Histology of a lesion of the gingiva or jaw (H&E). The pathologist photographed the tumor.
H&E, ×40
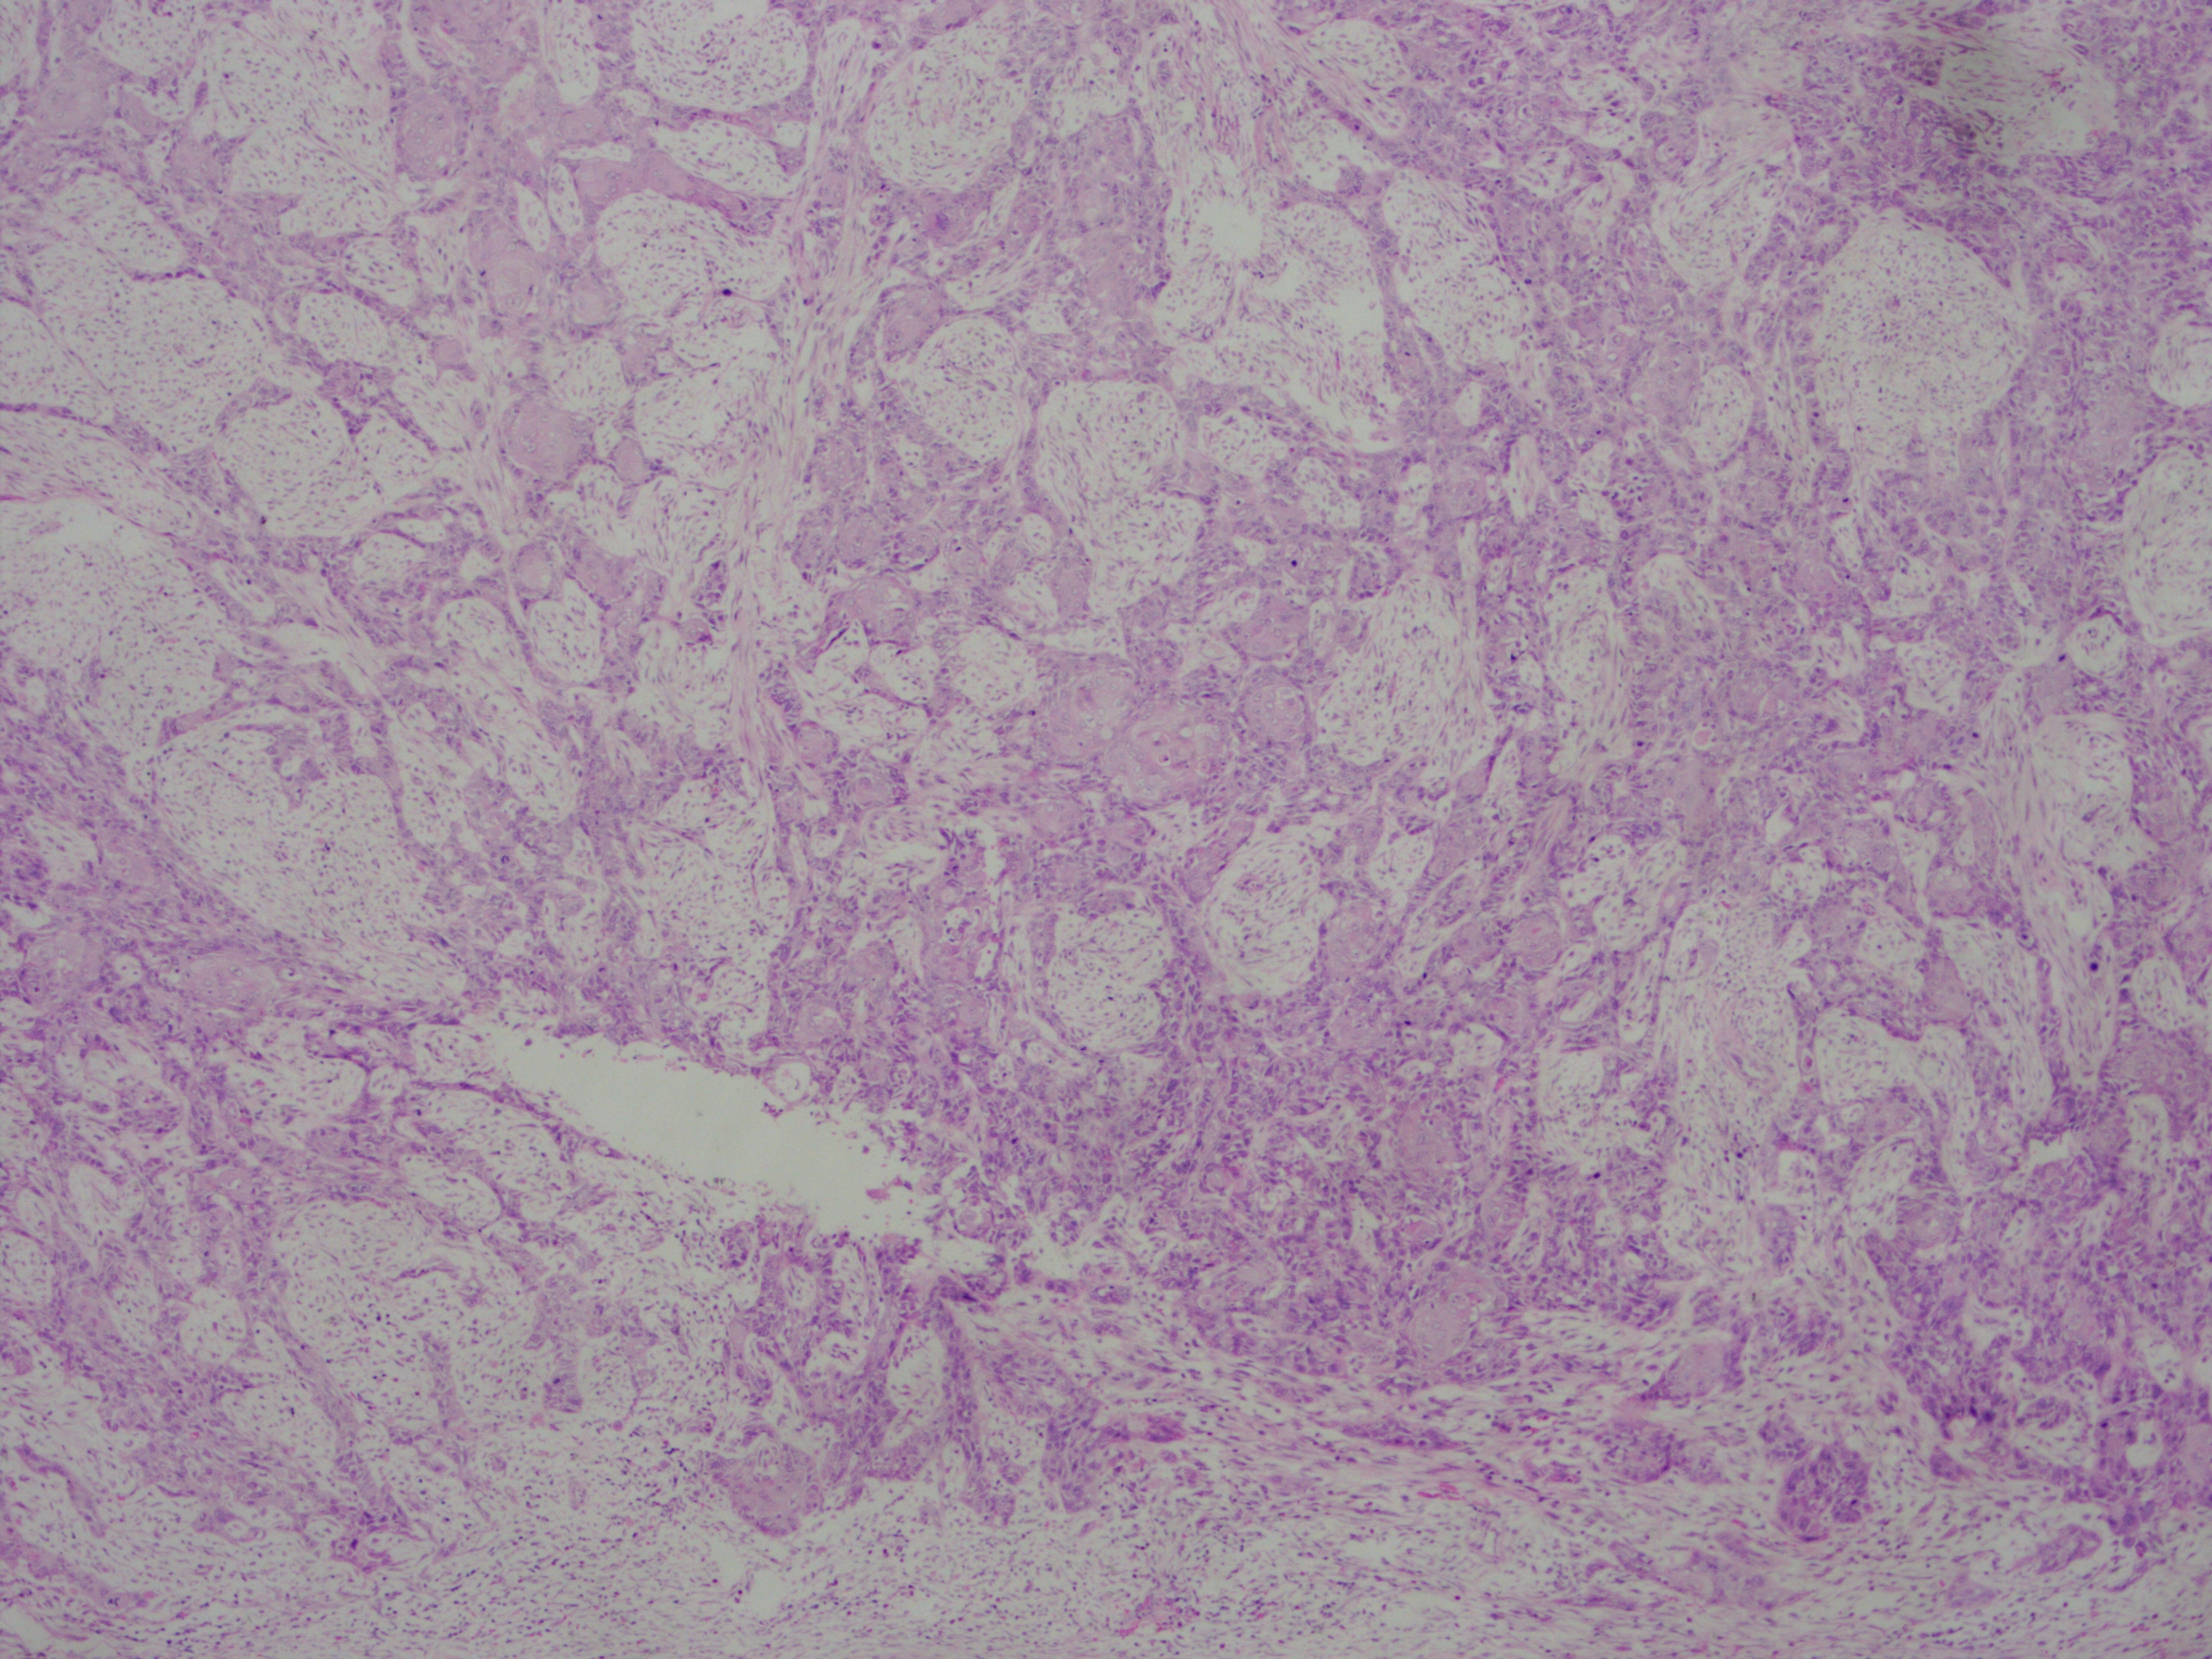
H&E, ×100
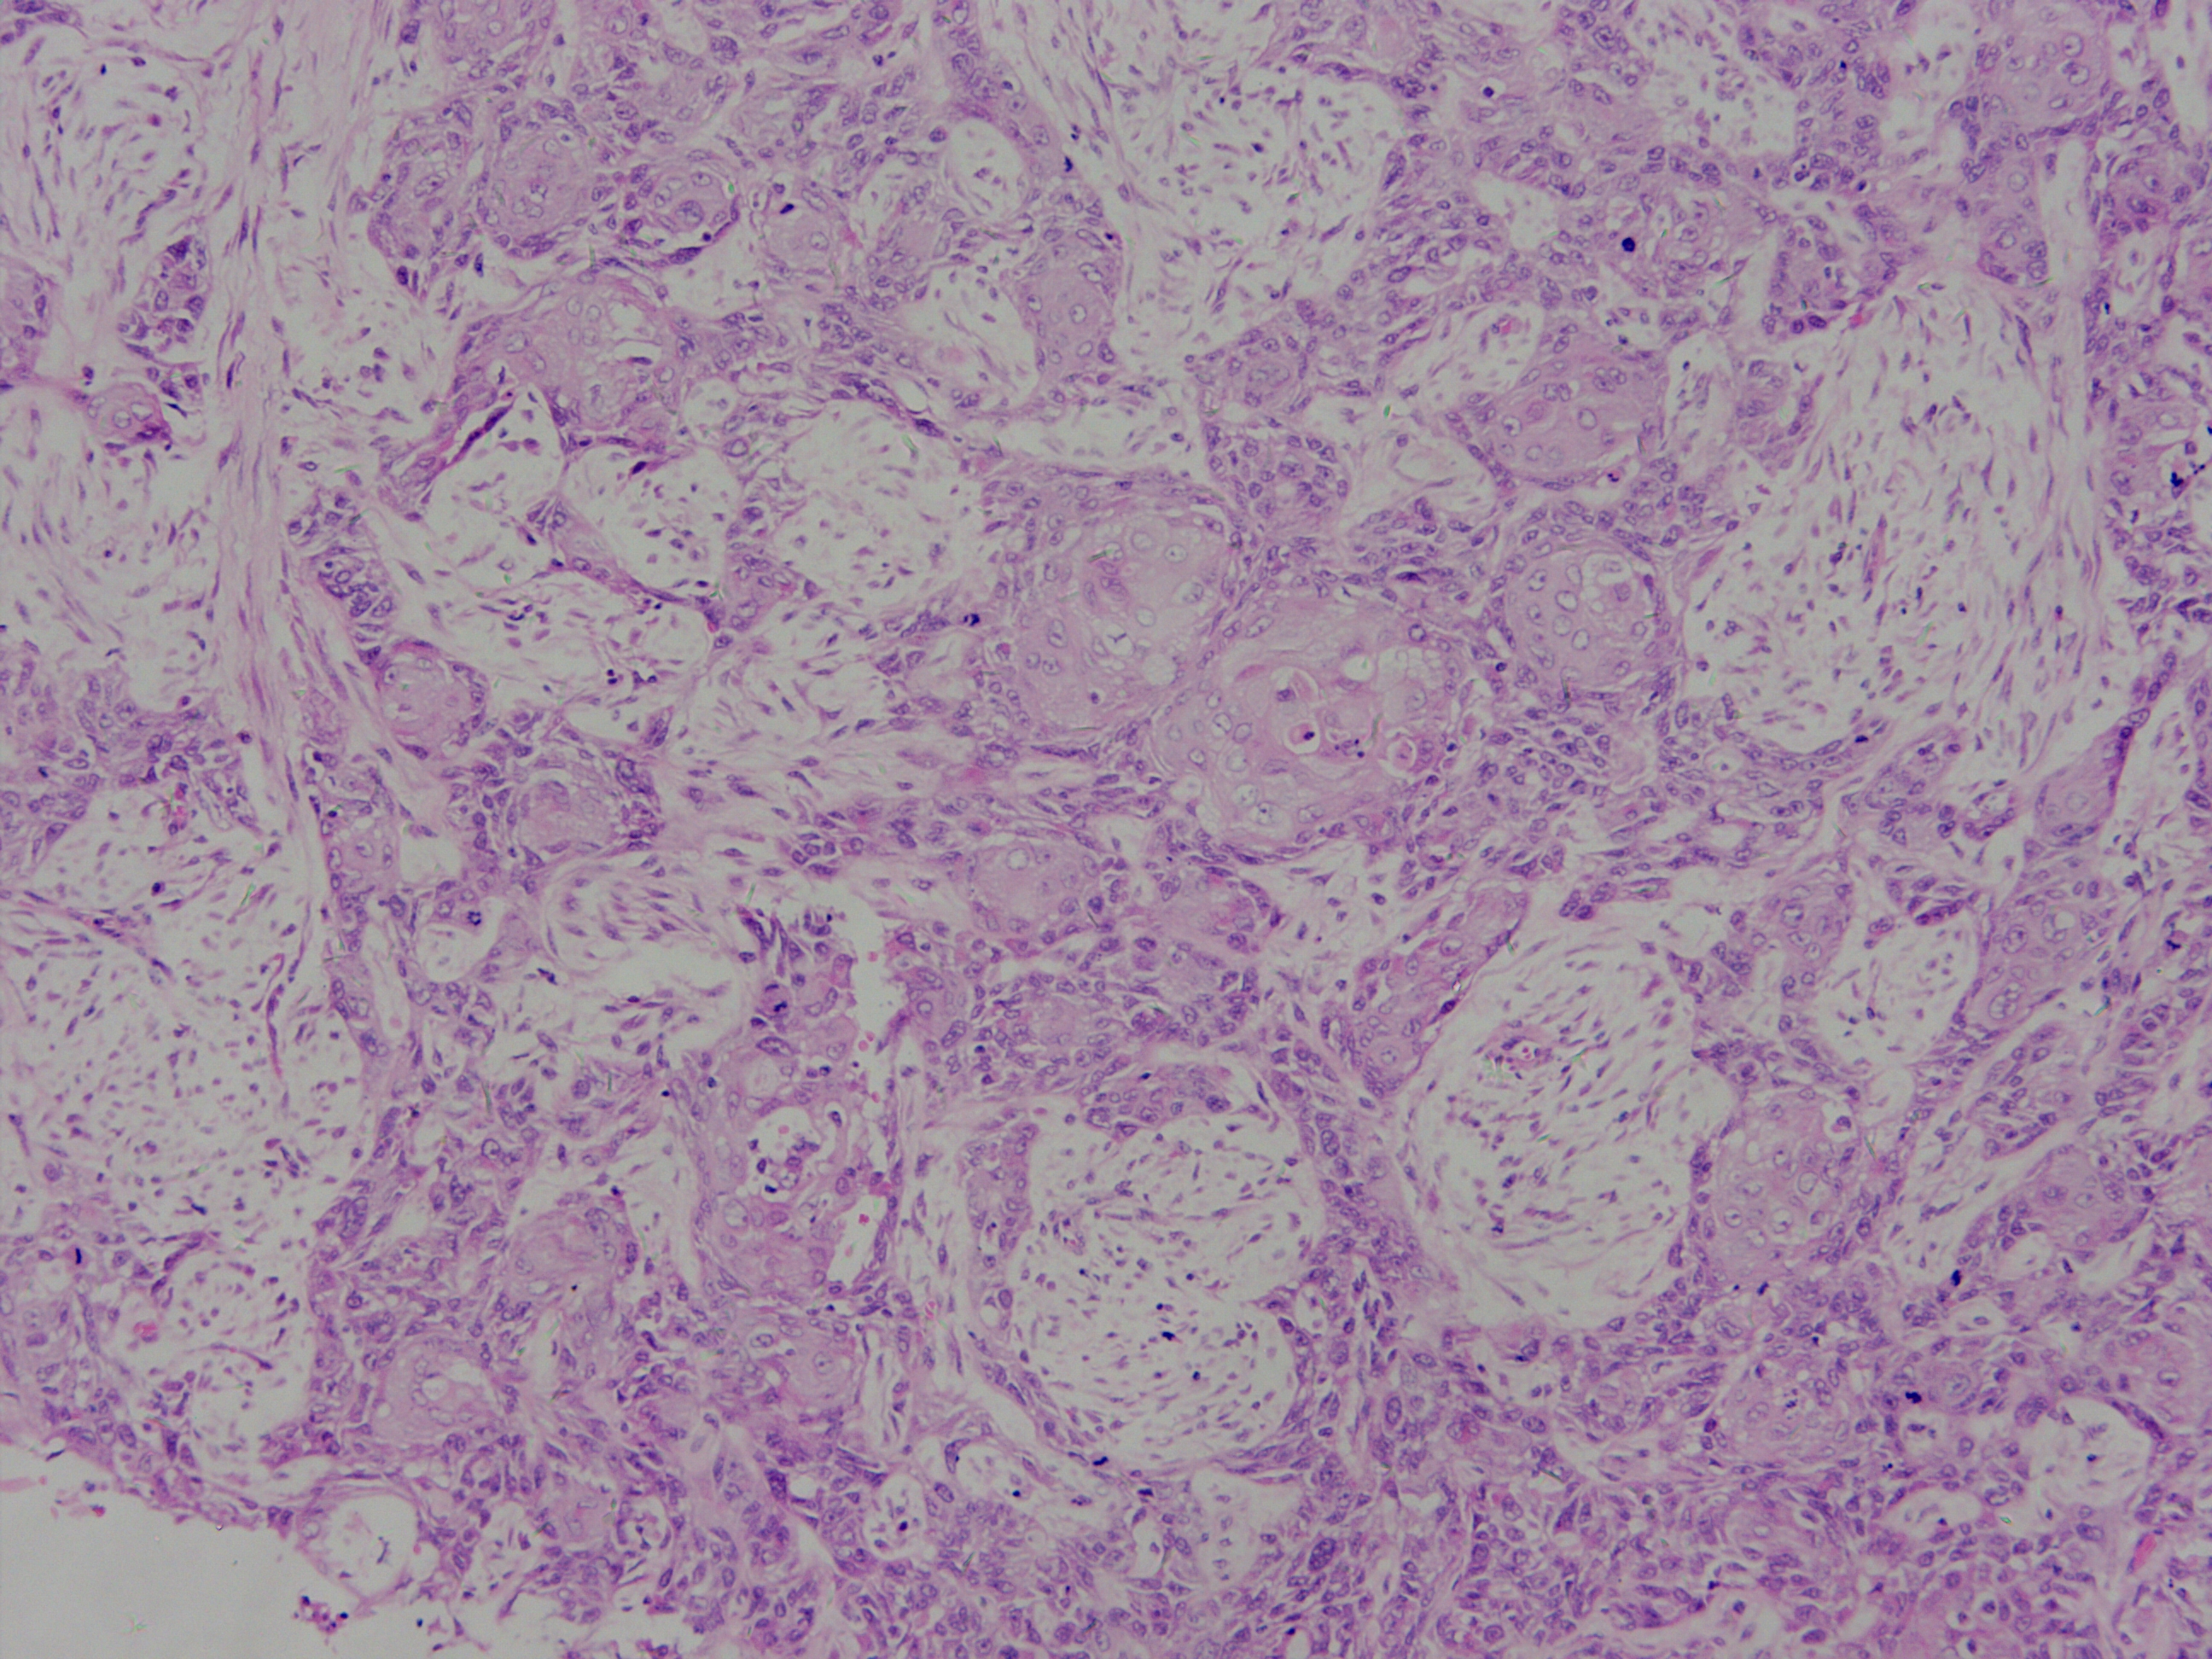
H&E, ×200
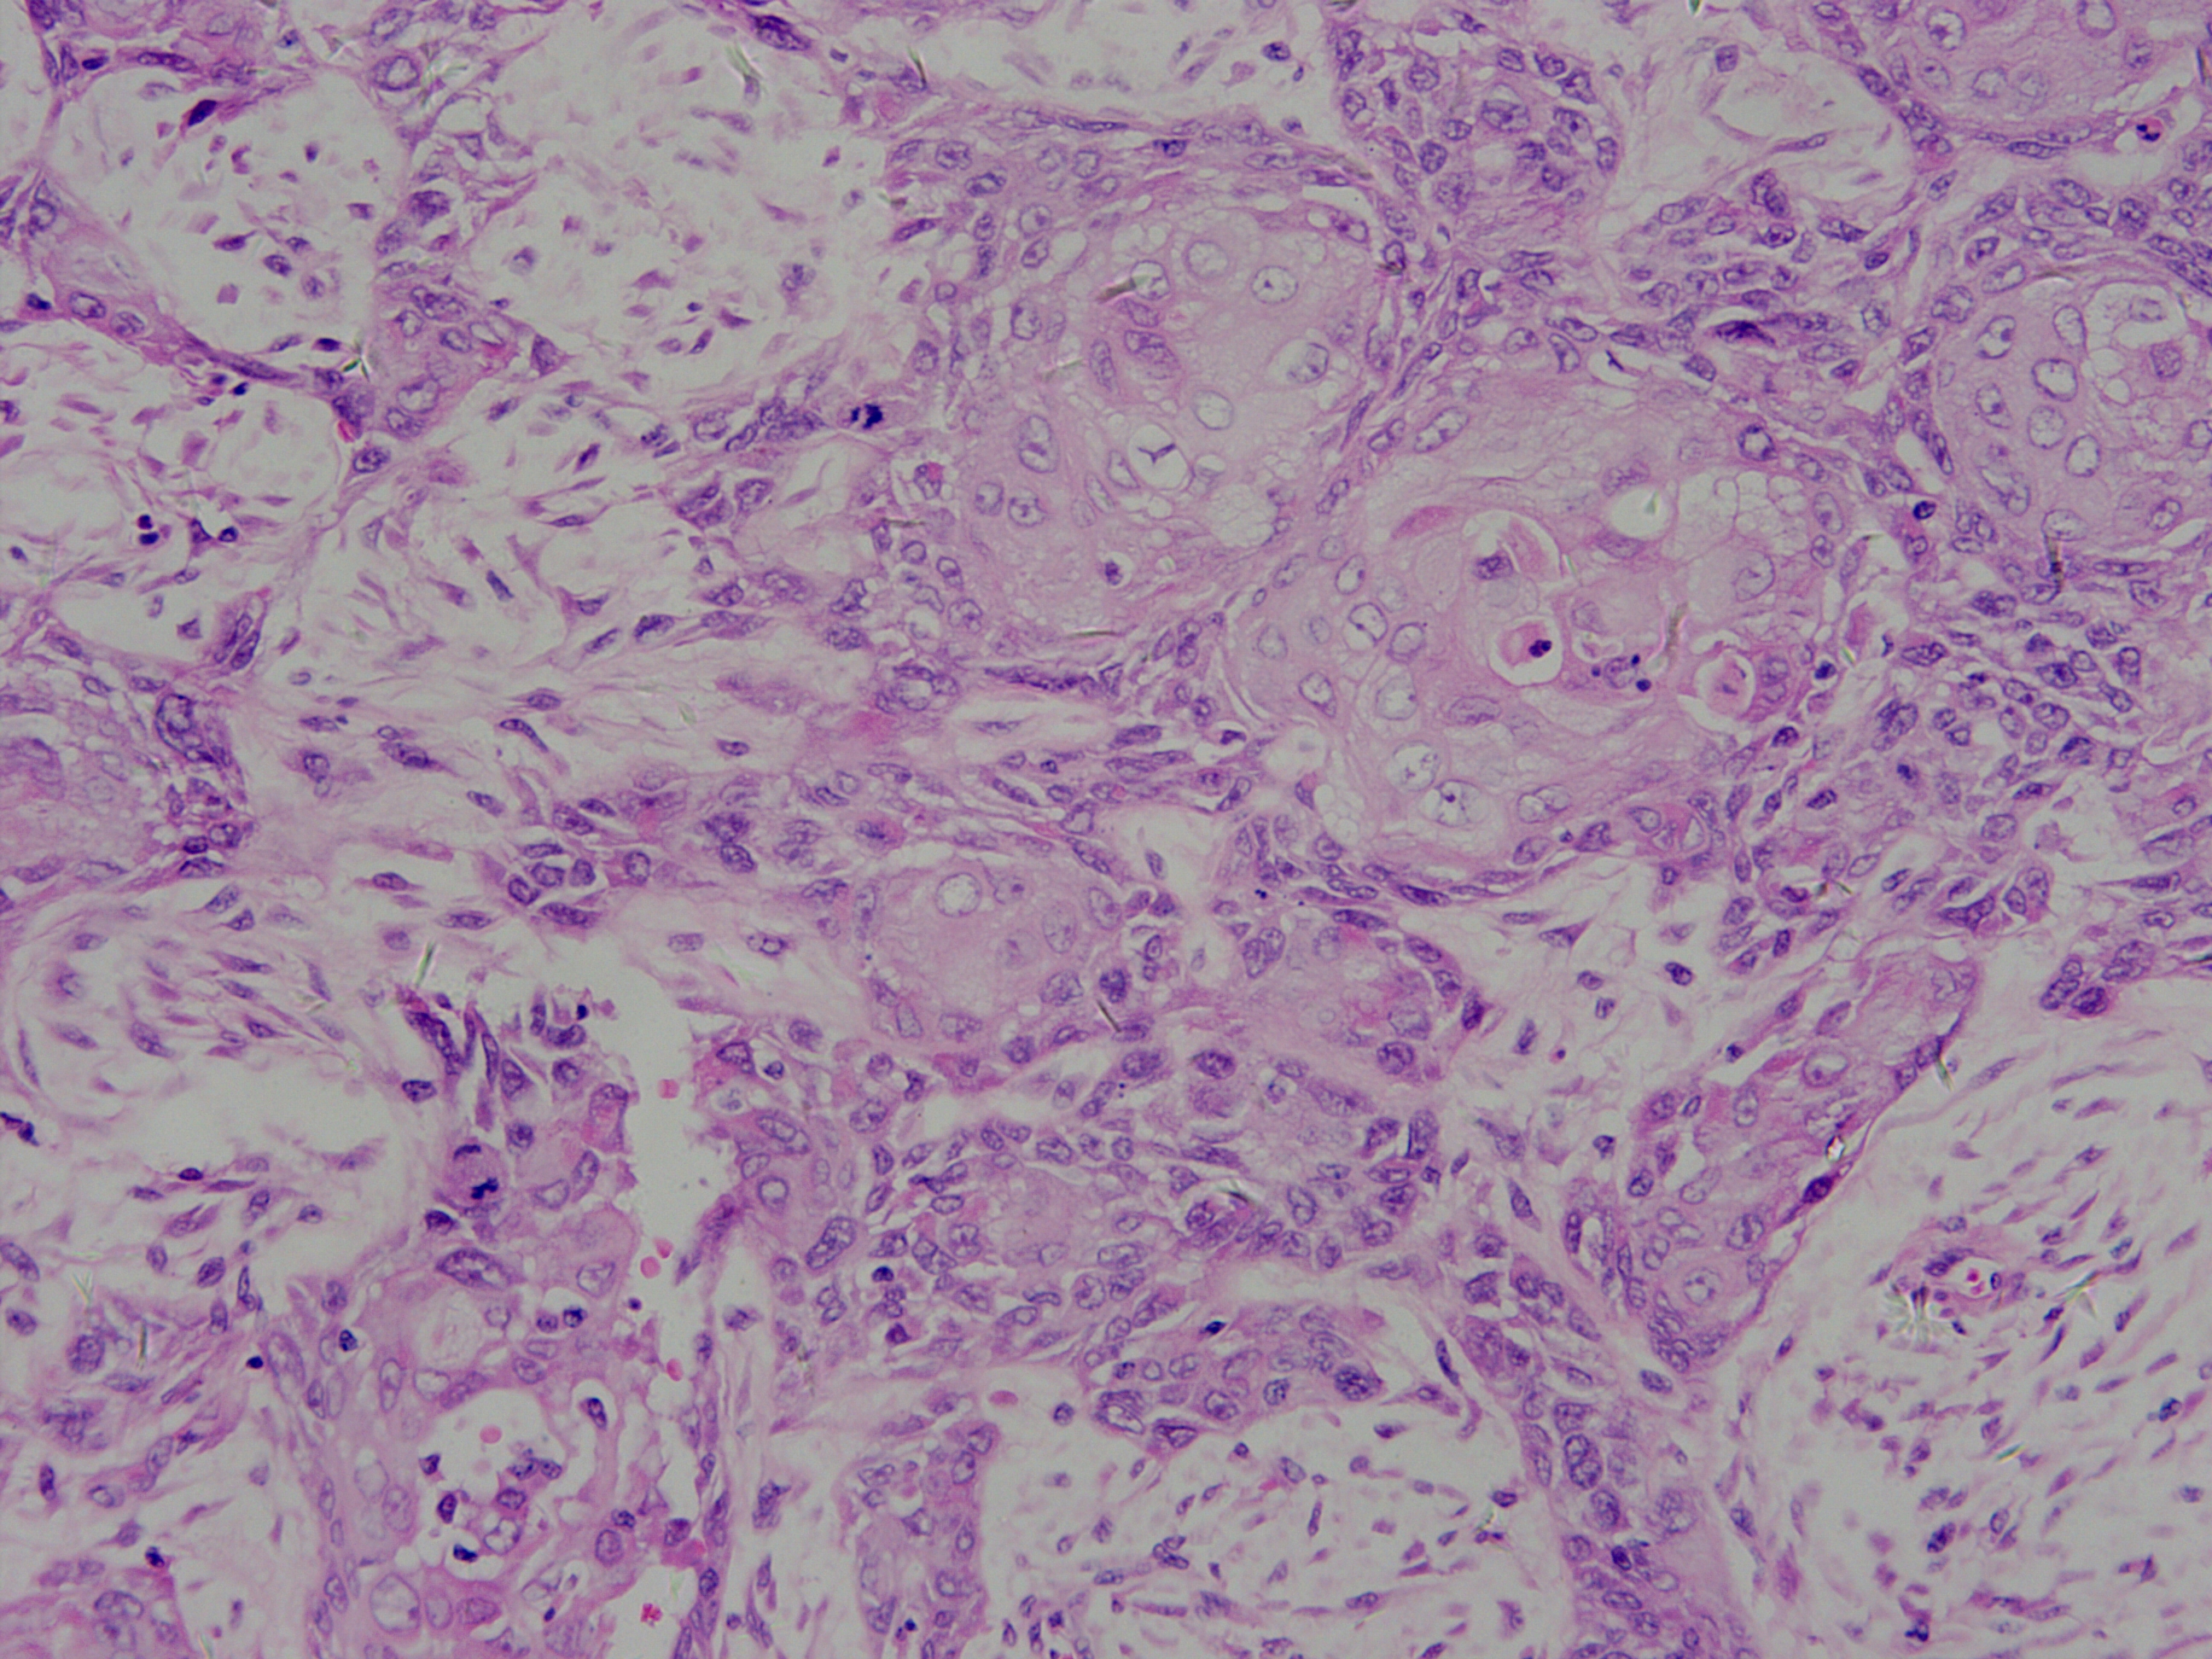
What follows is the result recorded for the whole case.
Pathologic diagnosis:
Oral squamous cell carcinoma, poorly differentiated.